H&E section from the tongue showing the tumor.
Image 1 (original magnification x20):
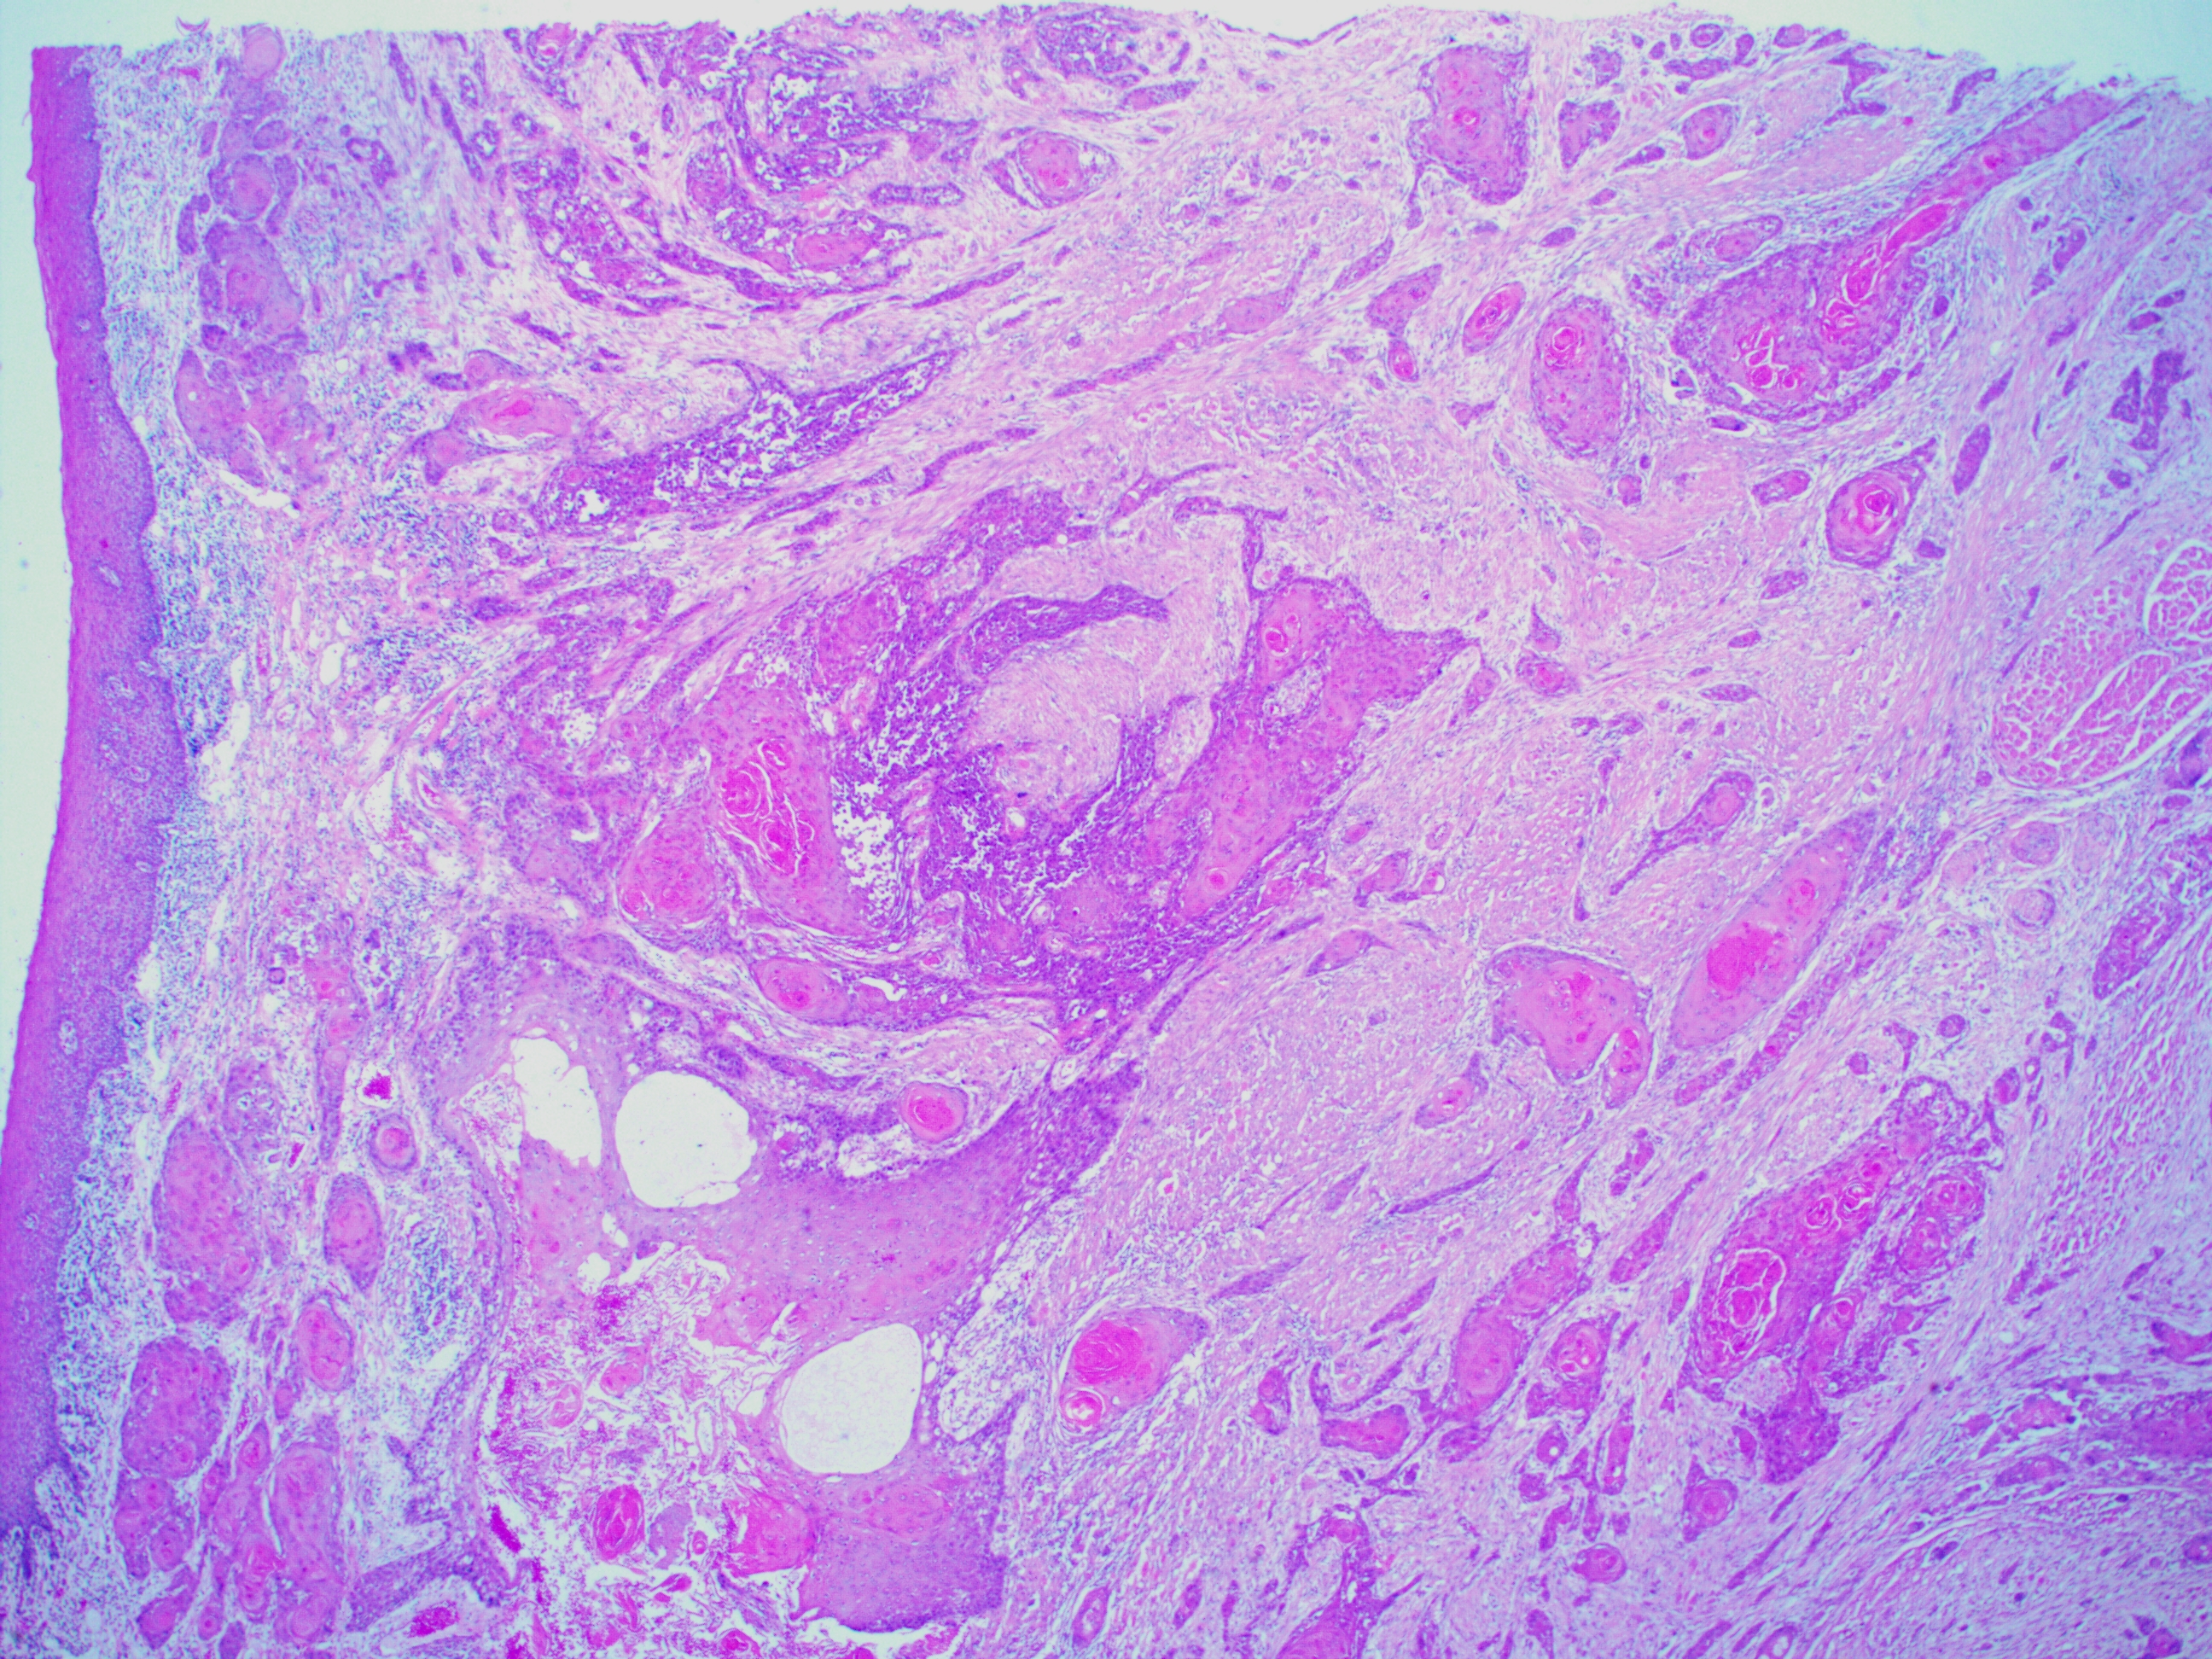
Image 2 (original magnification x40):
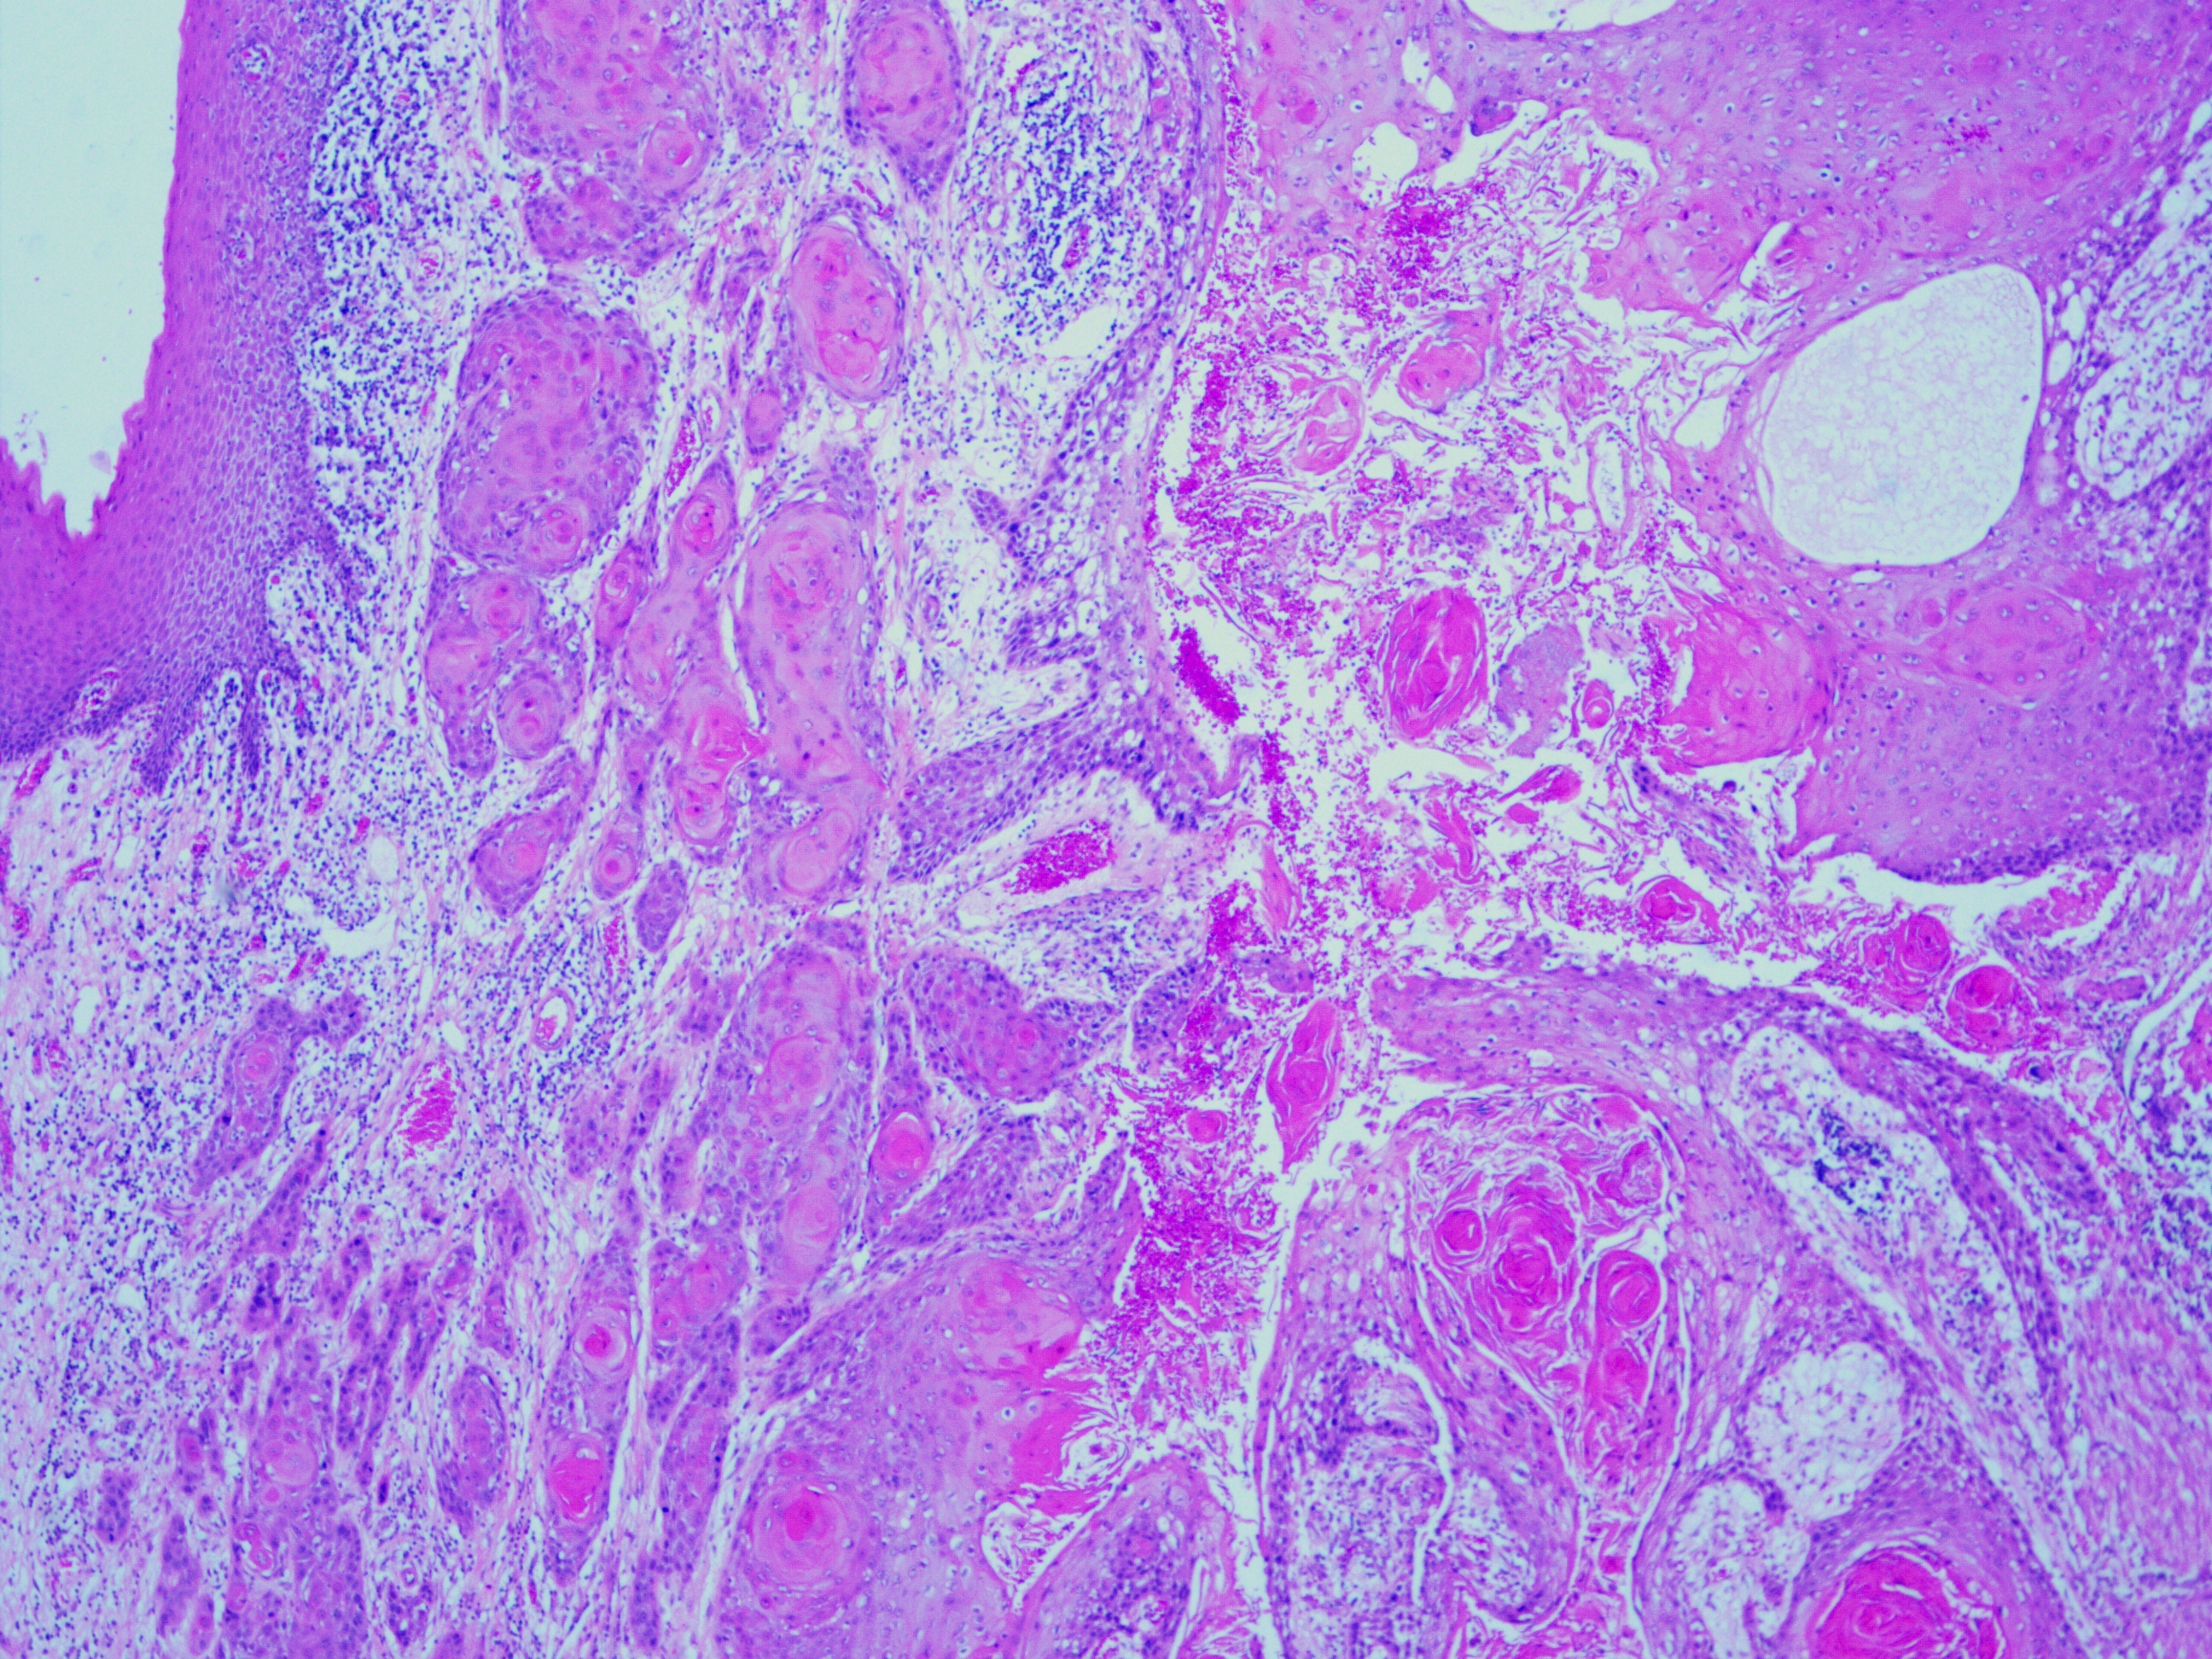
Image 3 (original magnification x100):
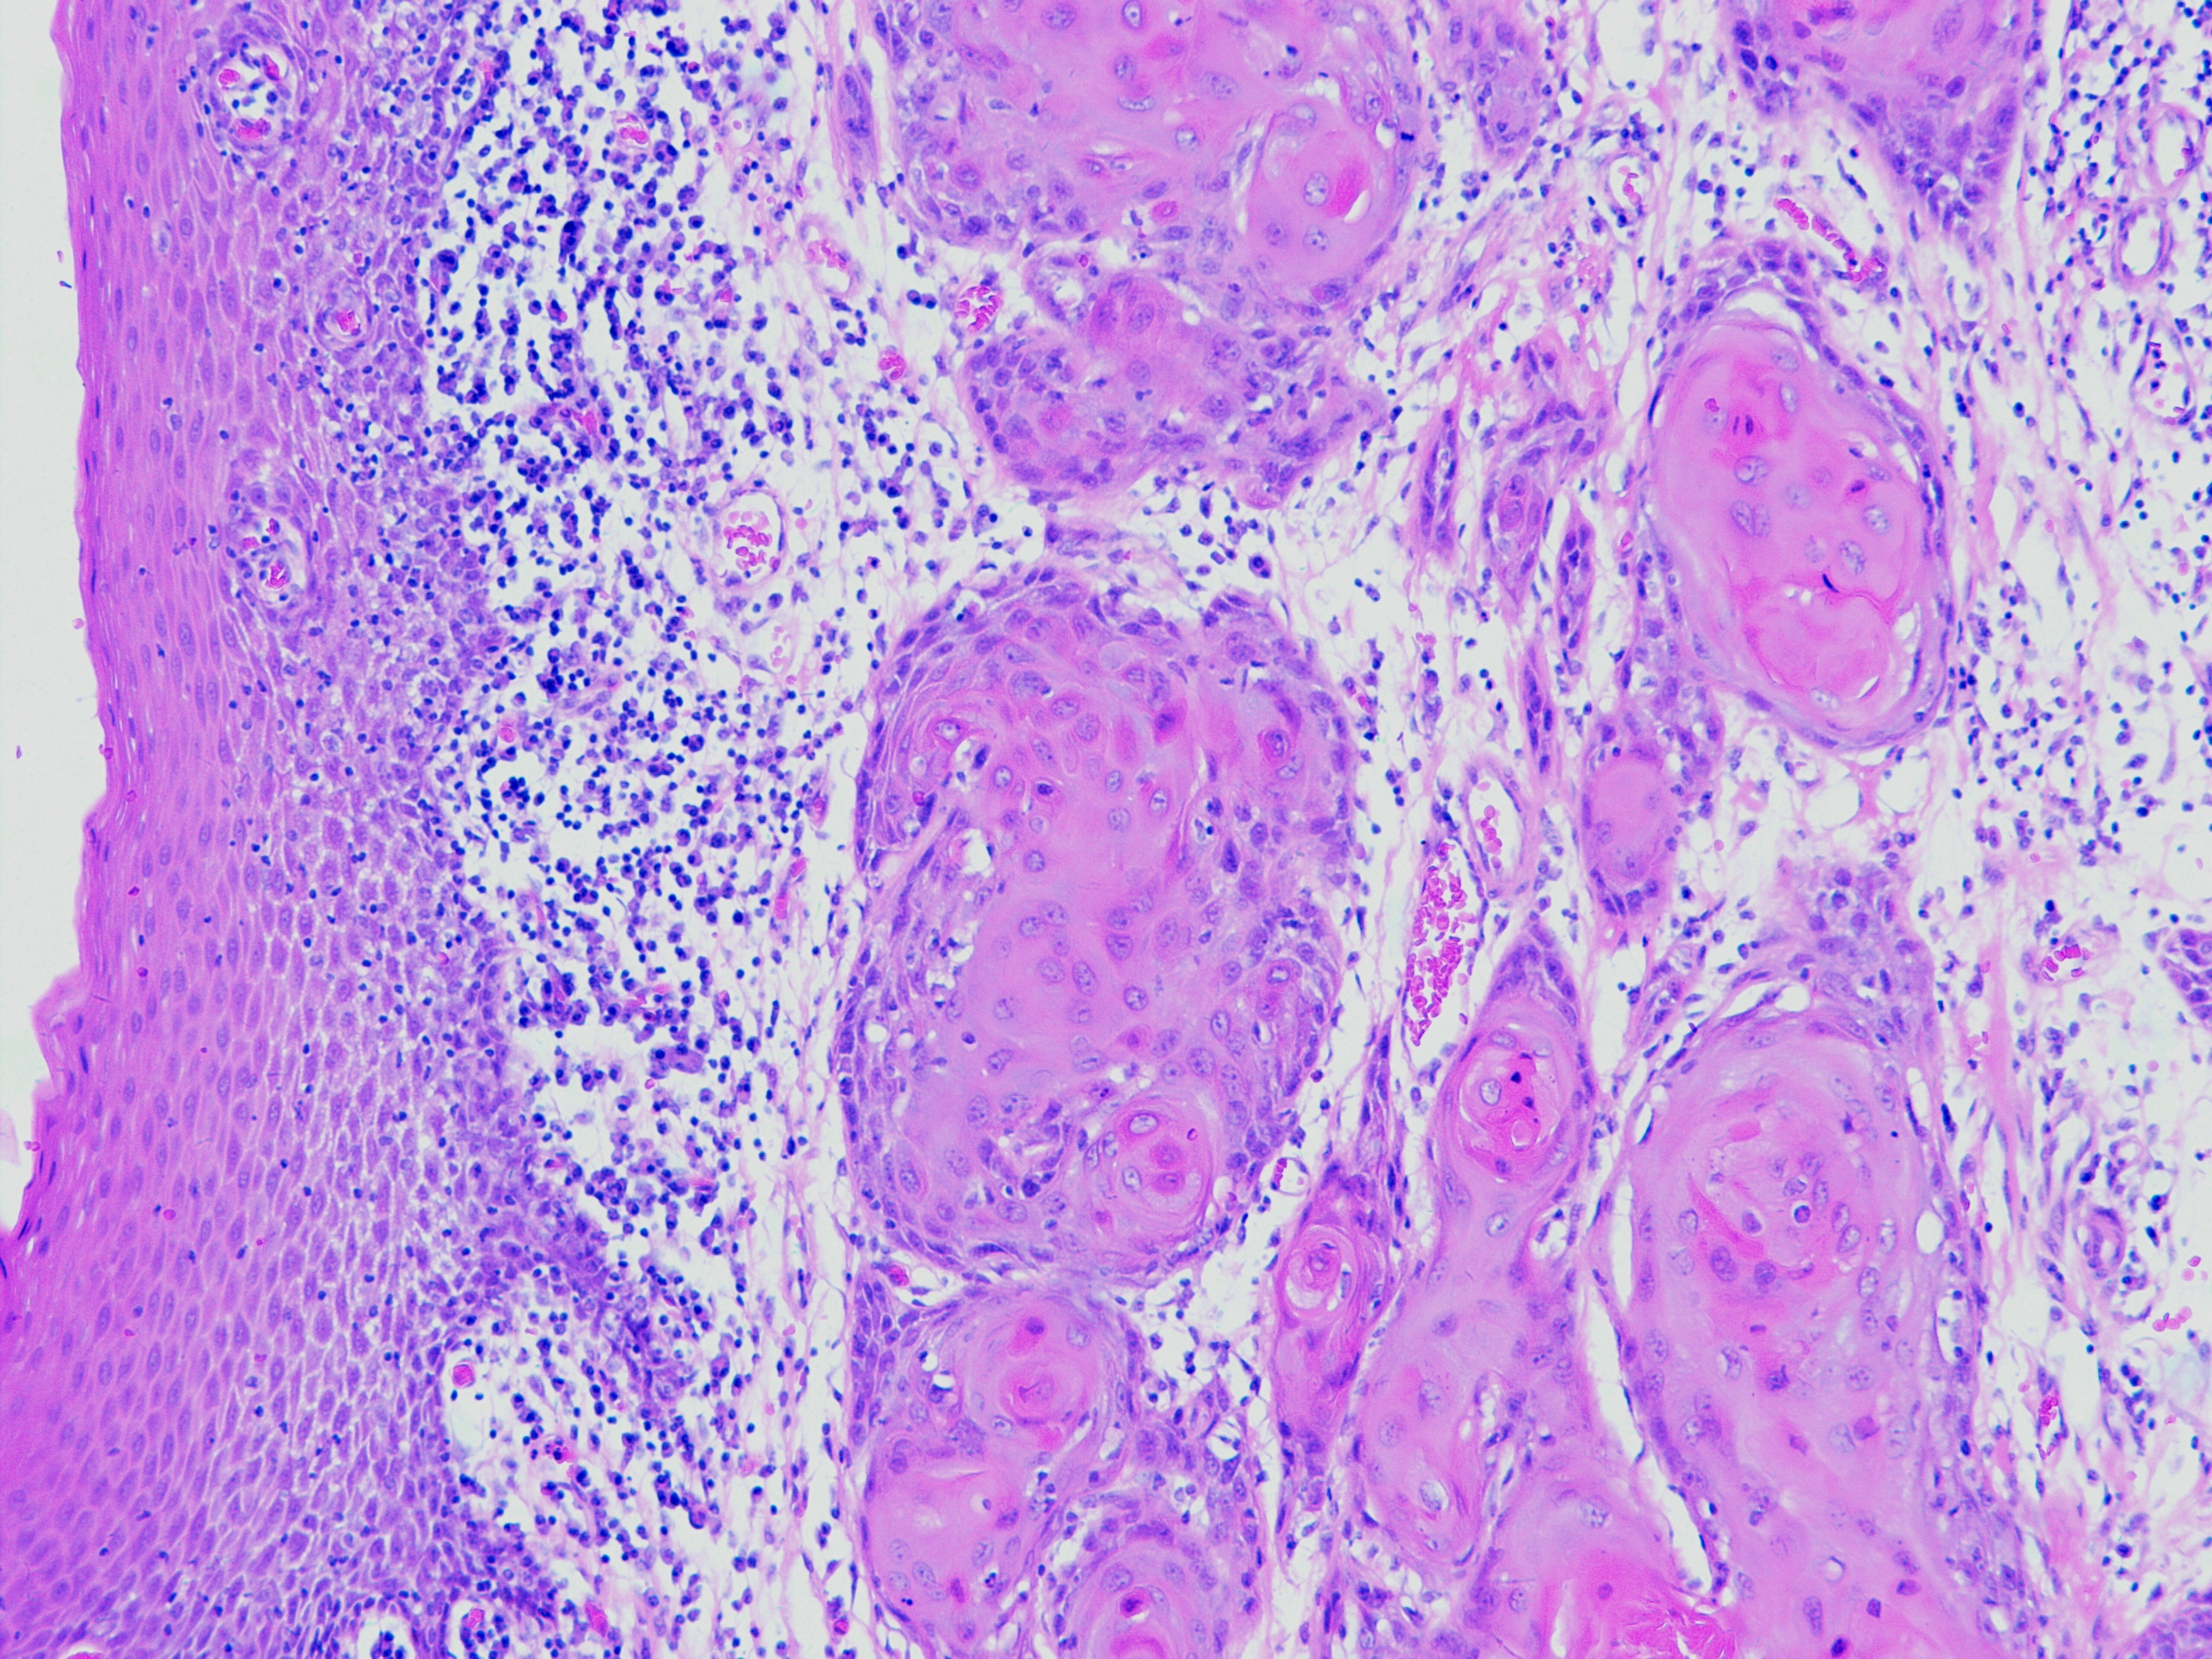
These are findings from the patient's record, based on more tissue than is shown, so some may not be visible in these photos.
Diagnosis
Well differentiated oral squamous cell carcinoma.
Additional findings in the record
The record notes regional lymph node metastasis. No evidence of vascular invasion or perineural invasion is recorded. The record gives the resection margin as clear of tumor.